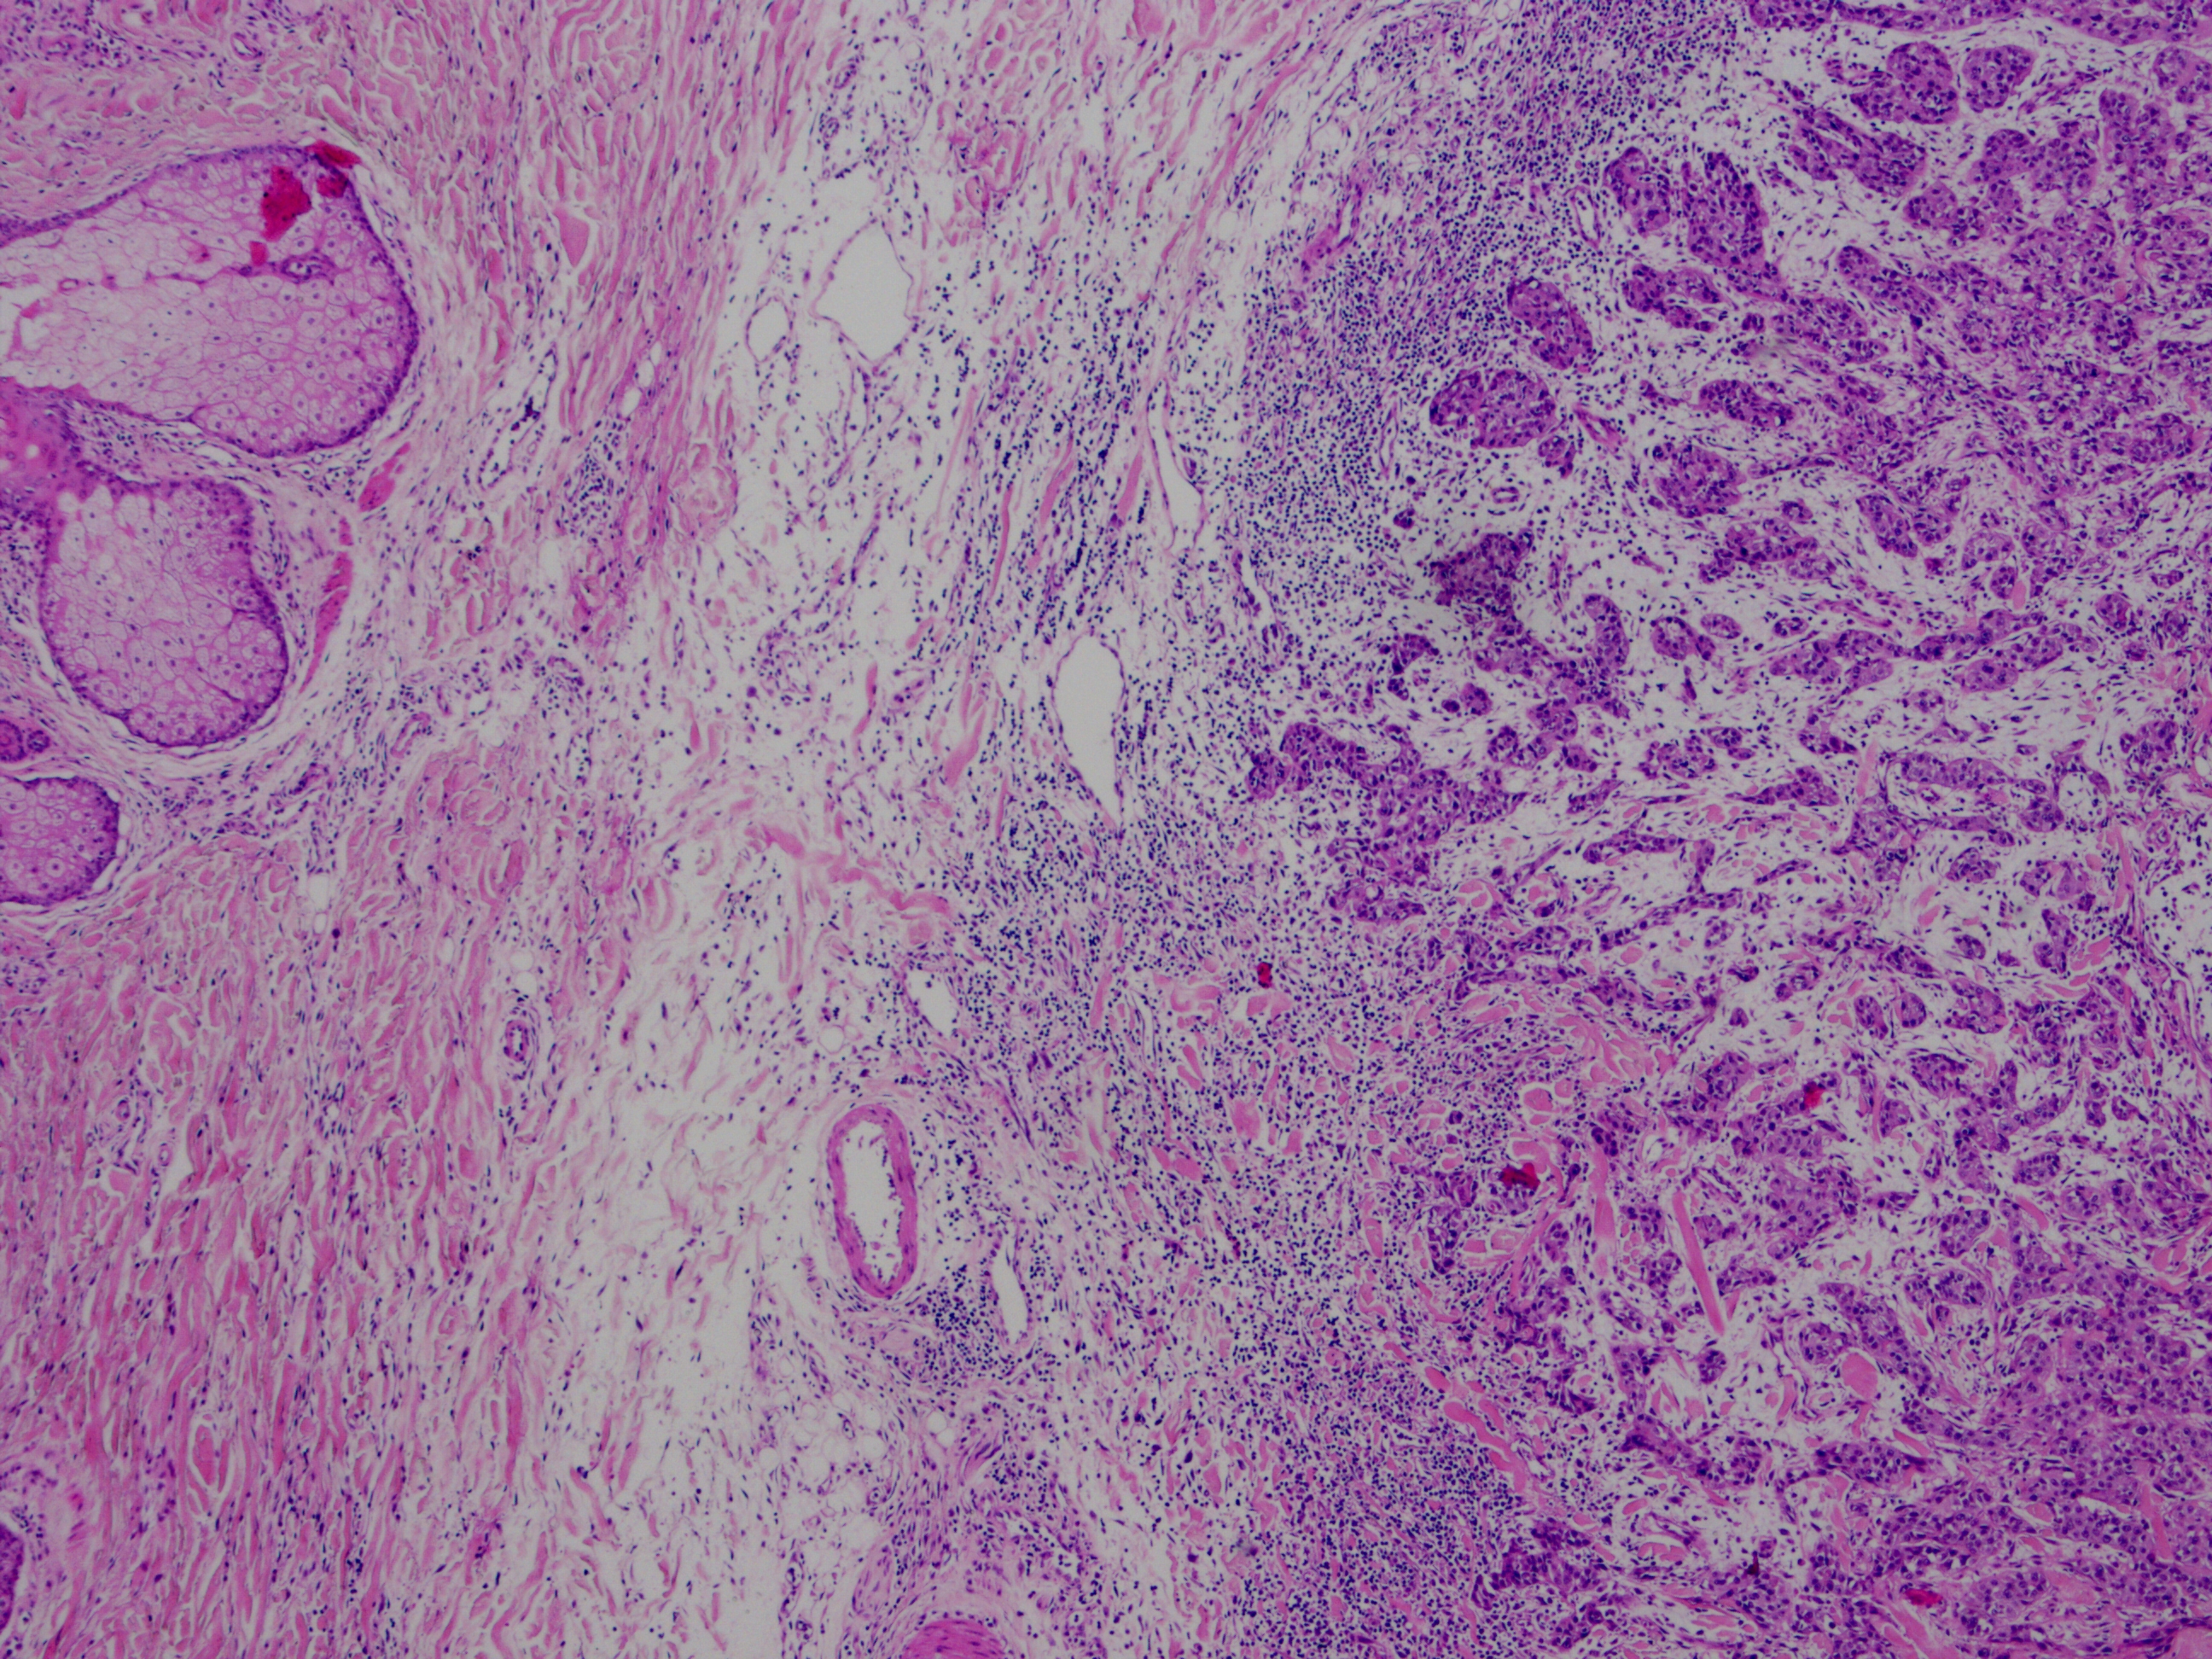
Image 1: H&E stain, original magnification x40.
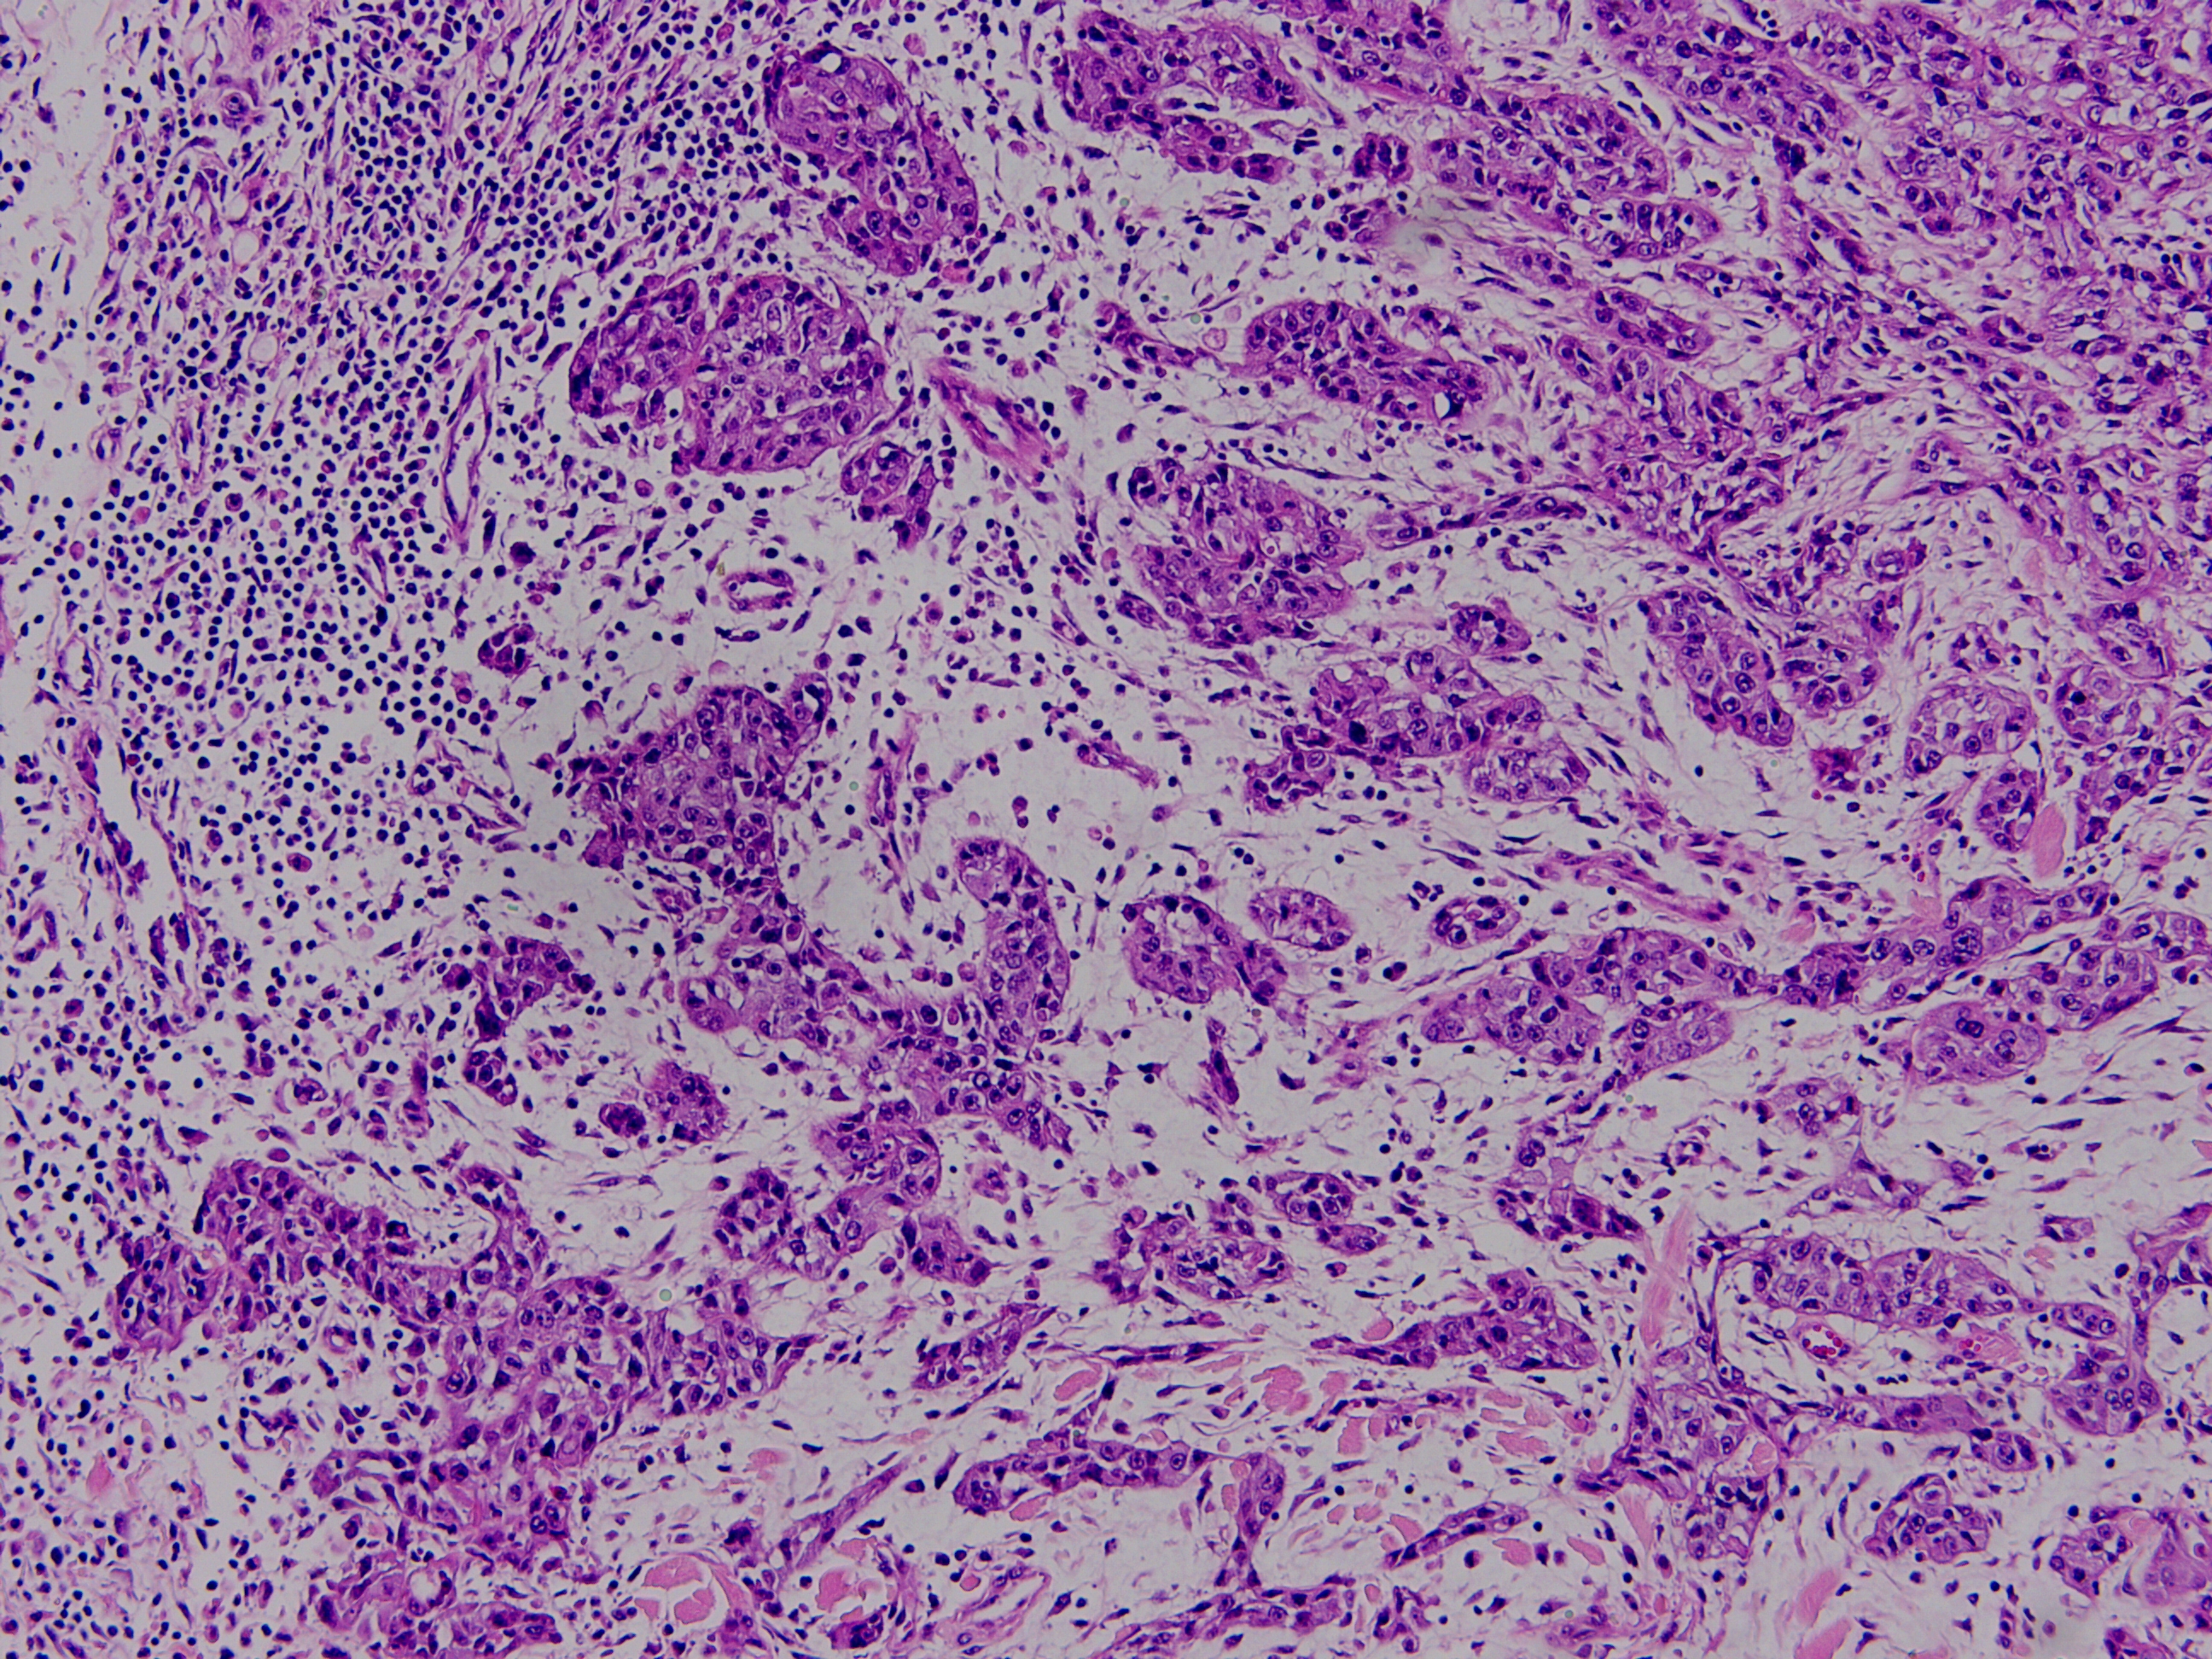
Image 2: H&E stain, original magnification x100.
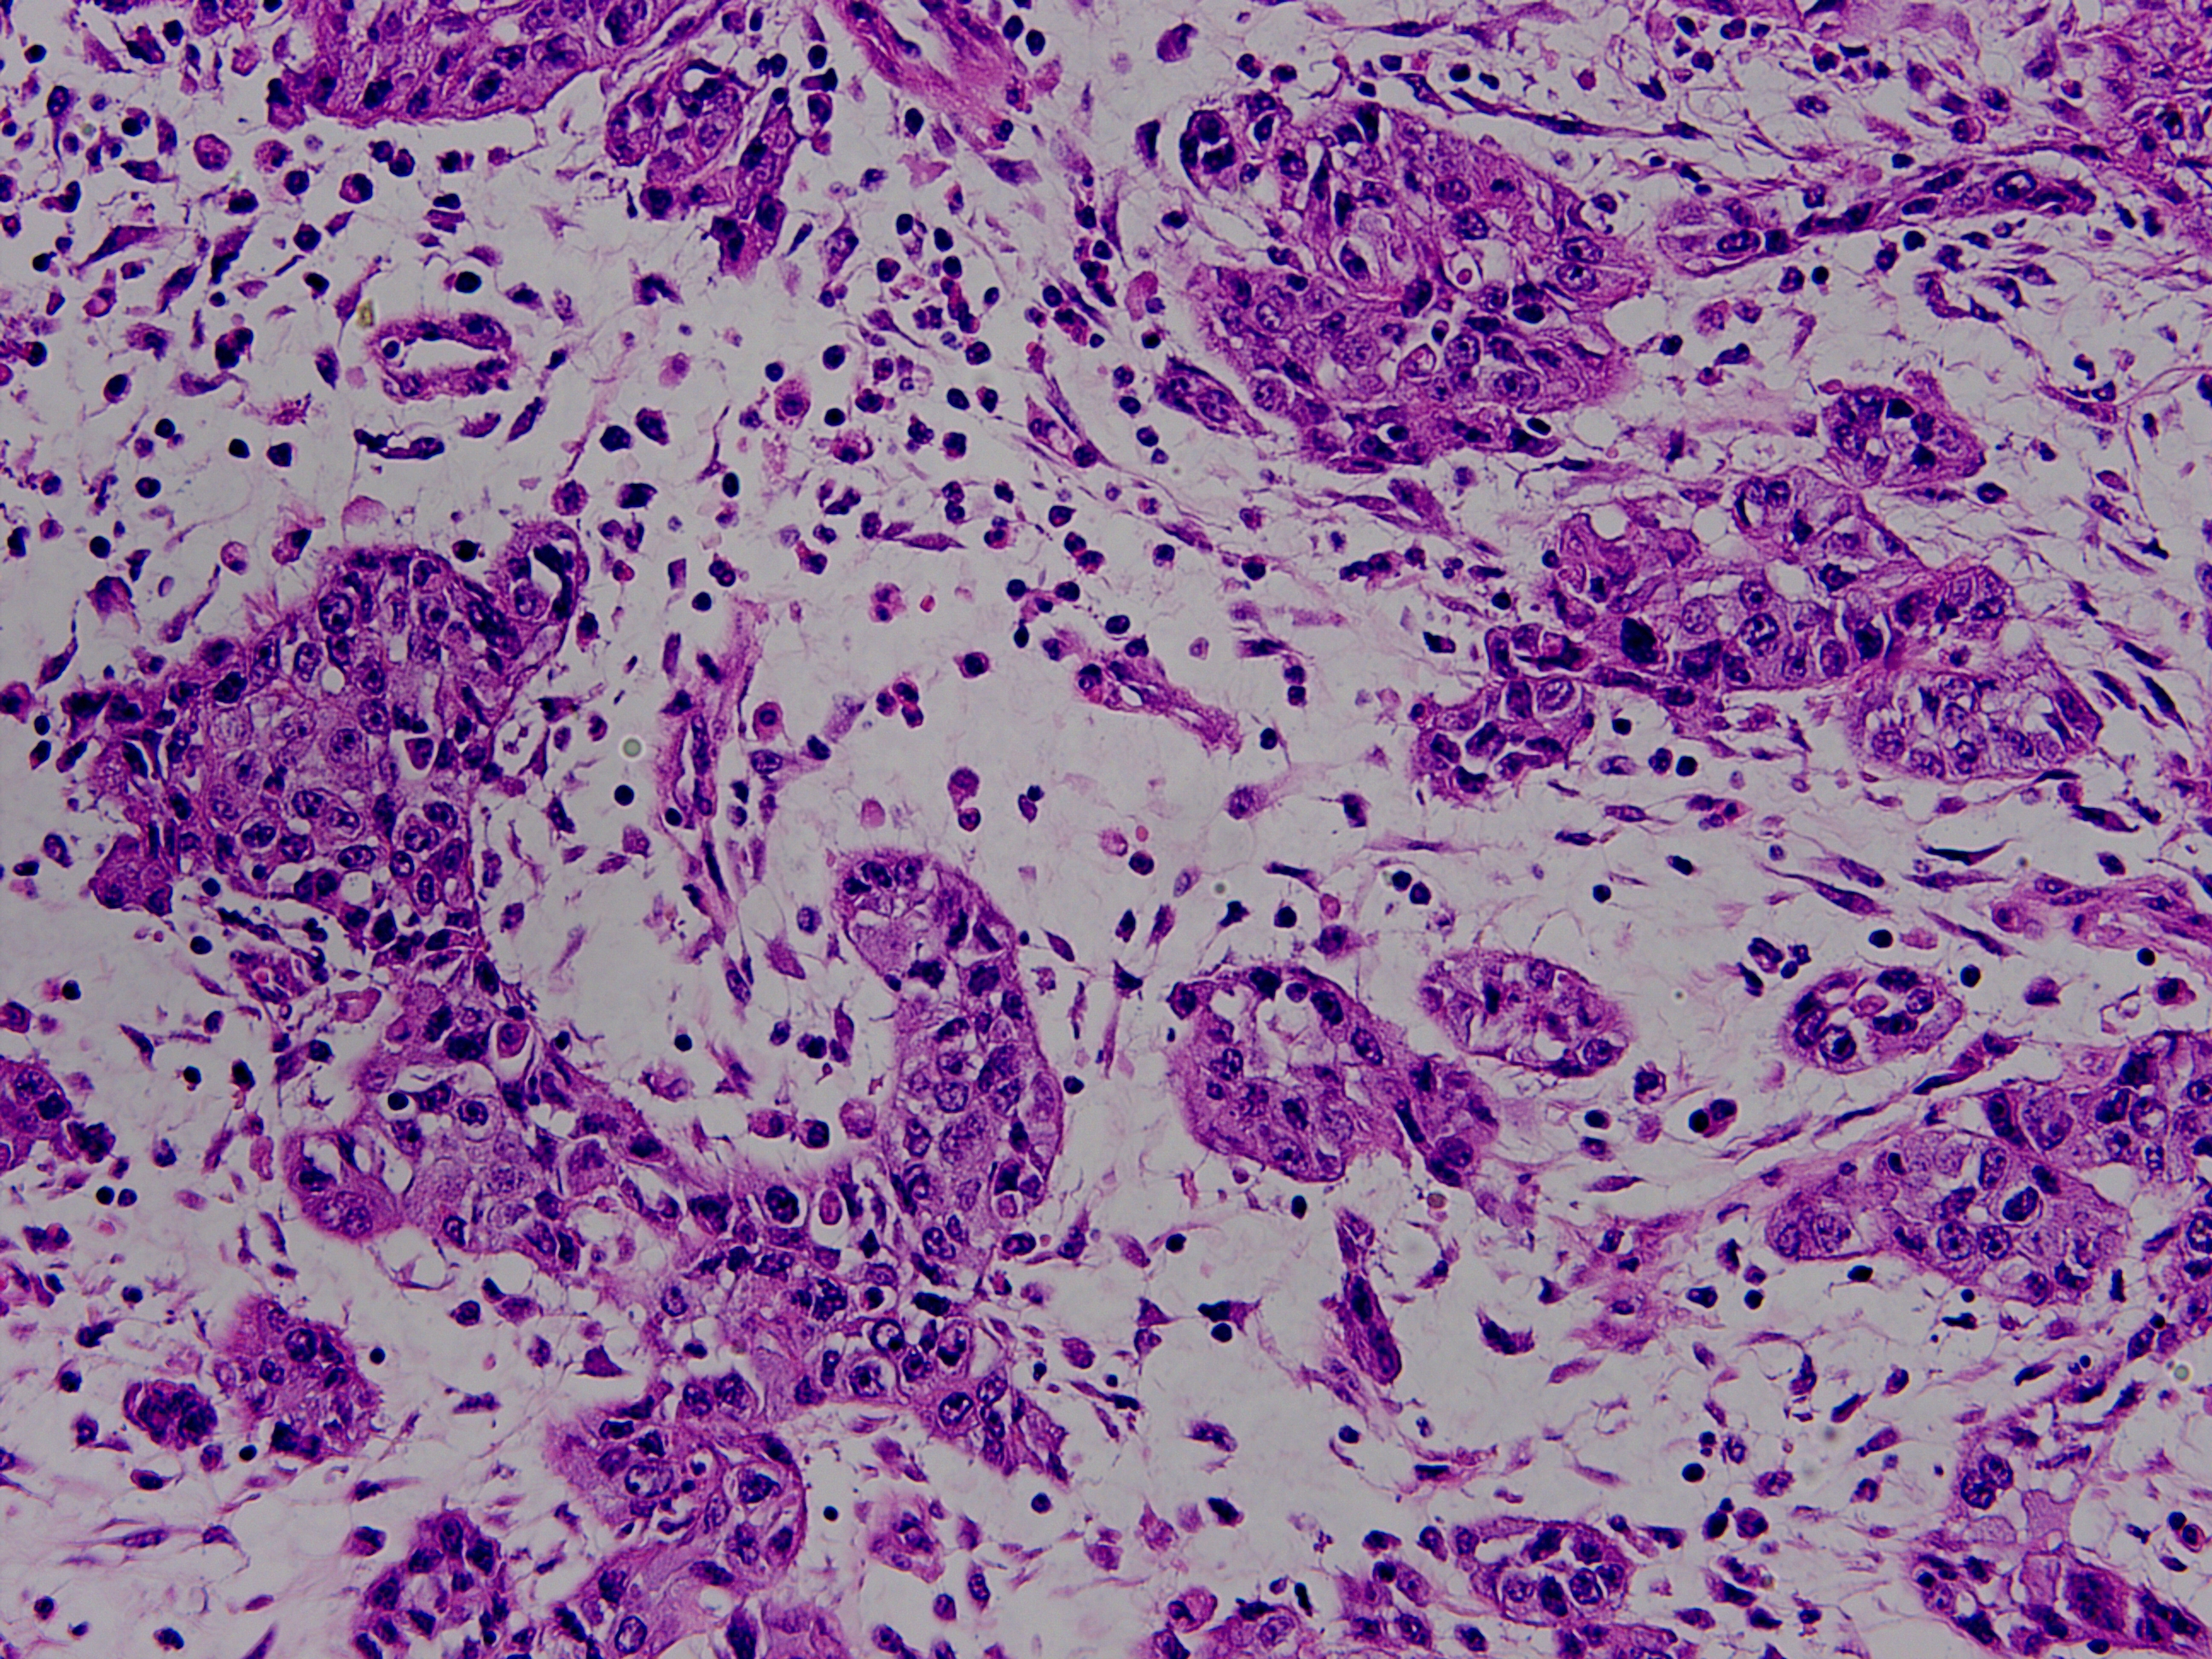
Image 3: H&E stain, original magnification x200.
Histology of a lesion of the gingiva or jaw (H&E). The pathologist photographed the tumor.
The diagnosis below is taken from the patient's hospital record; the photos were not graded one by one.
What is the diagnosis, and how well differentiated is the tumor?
Oral squamous cell carcinoma, poorly differentiated.